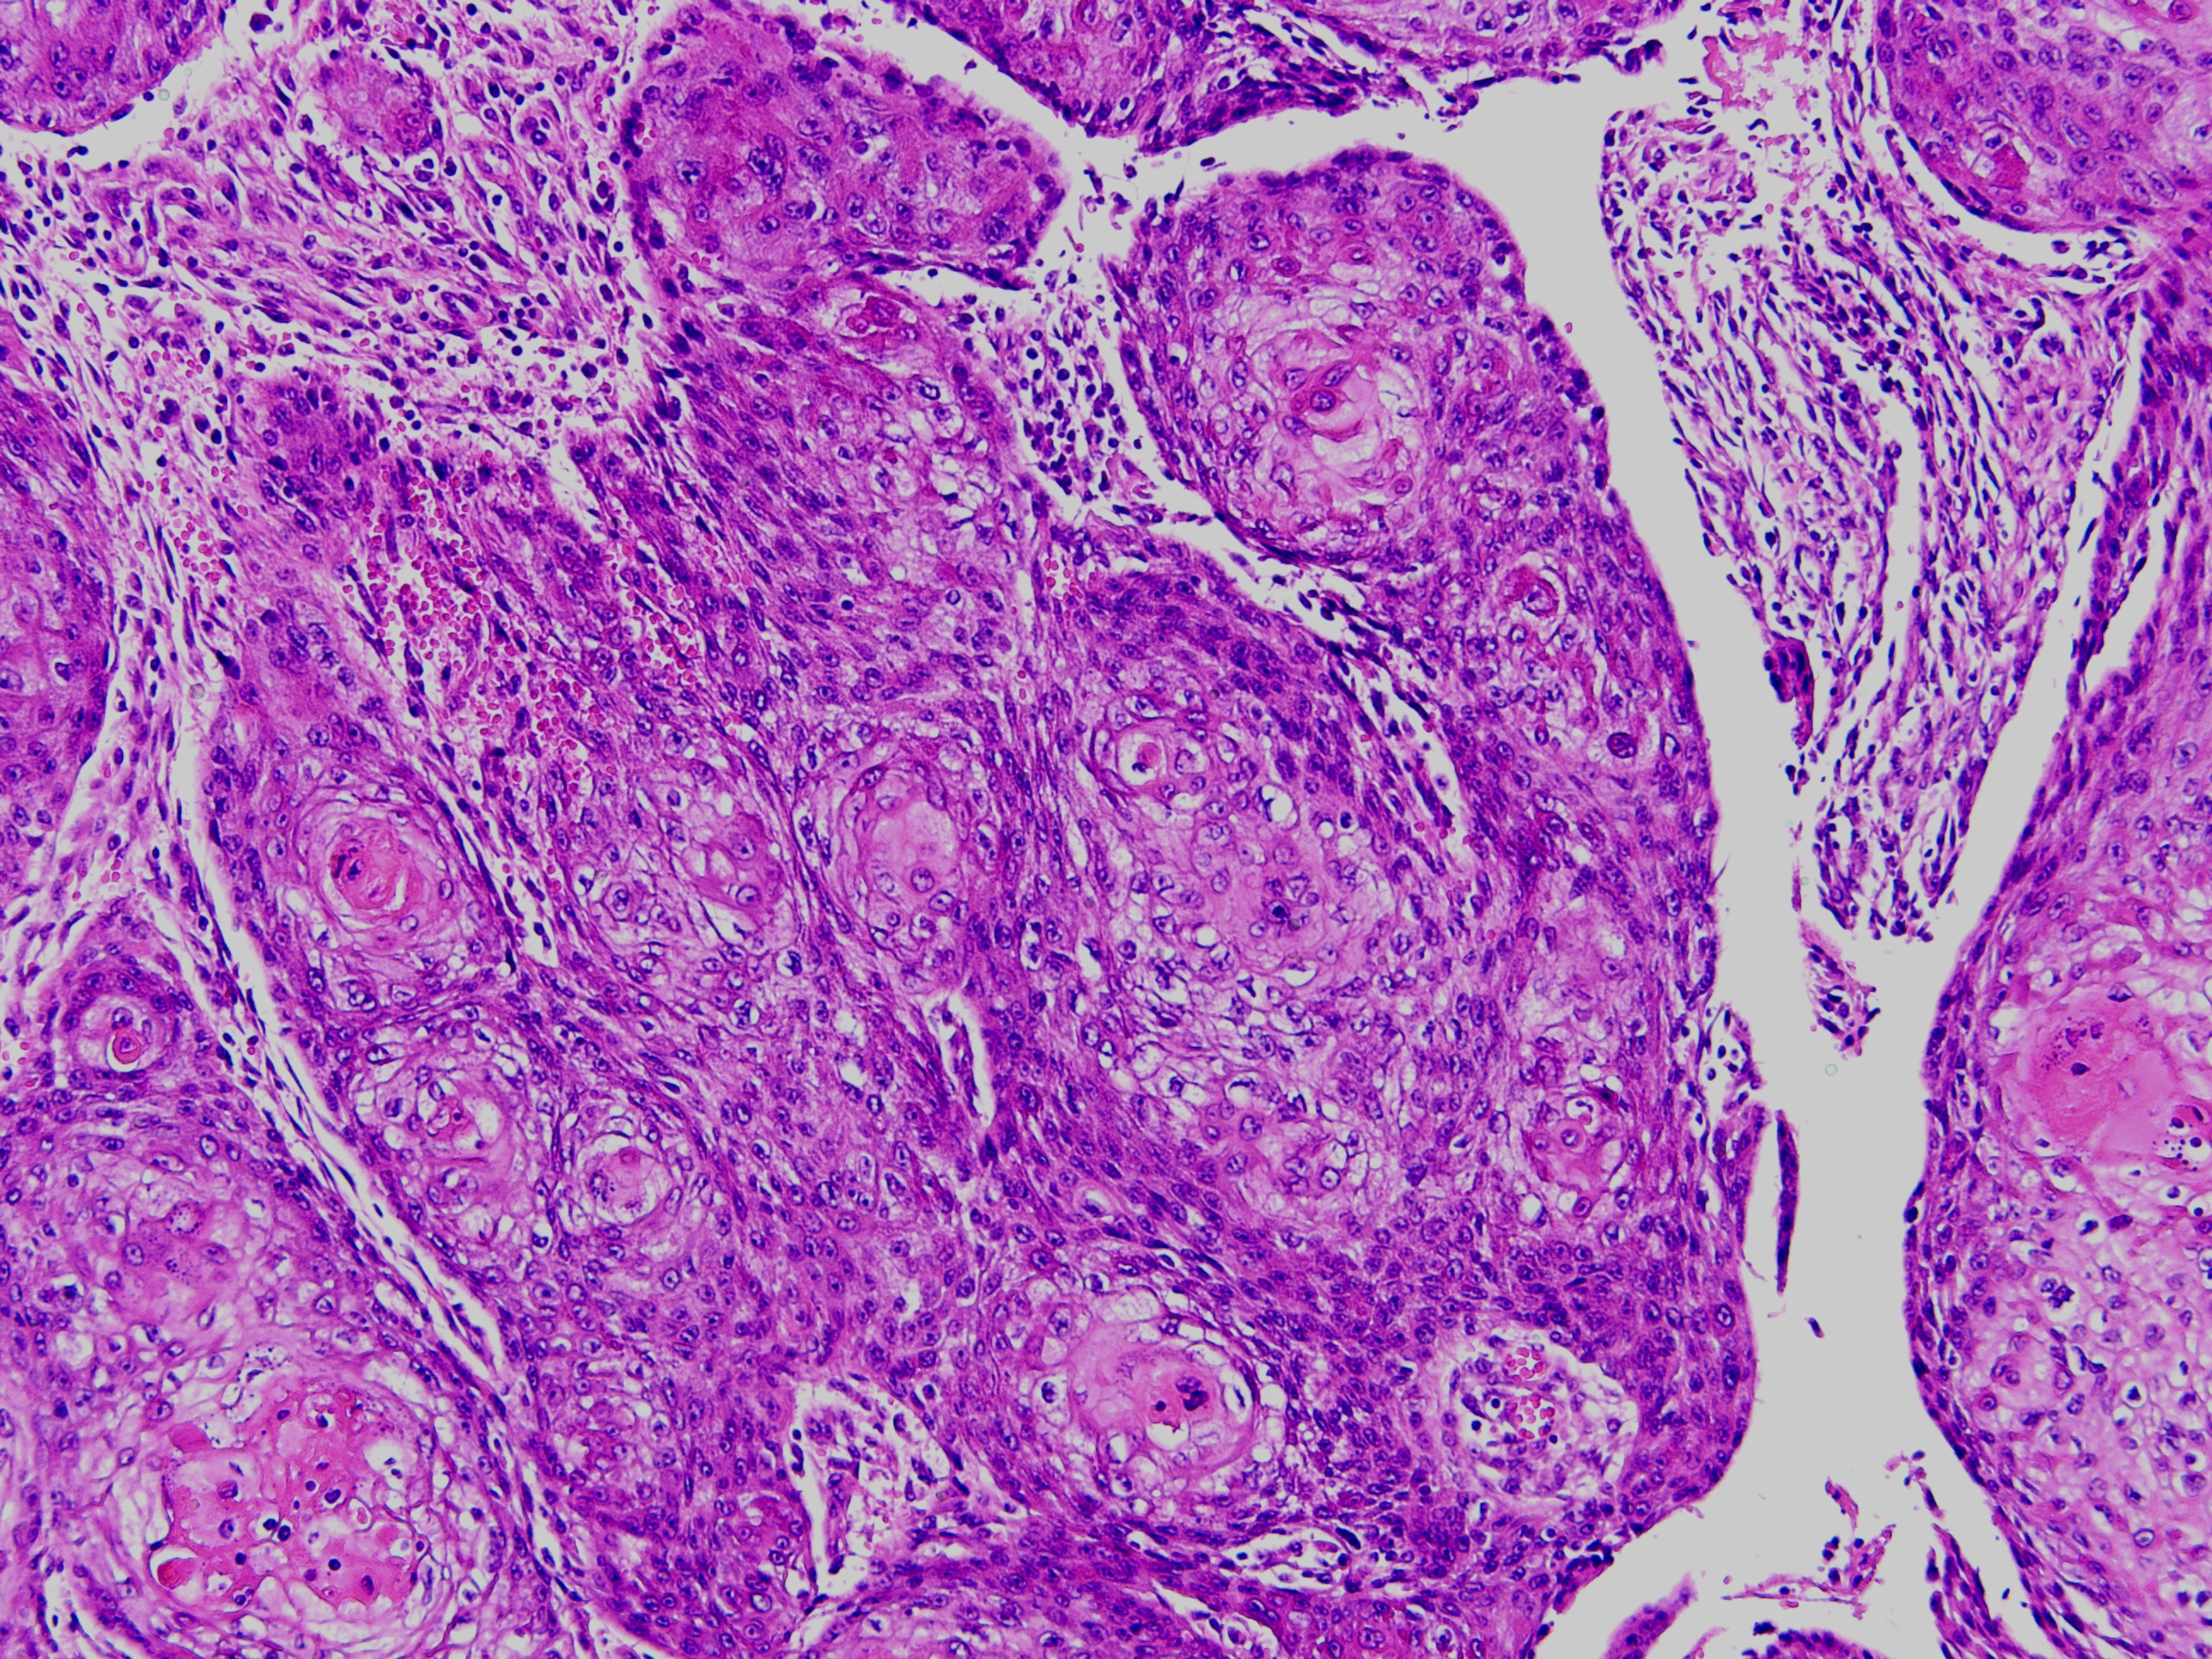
Above: ×100.
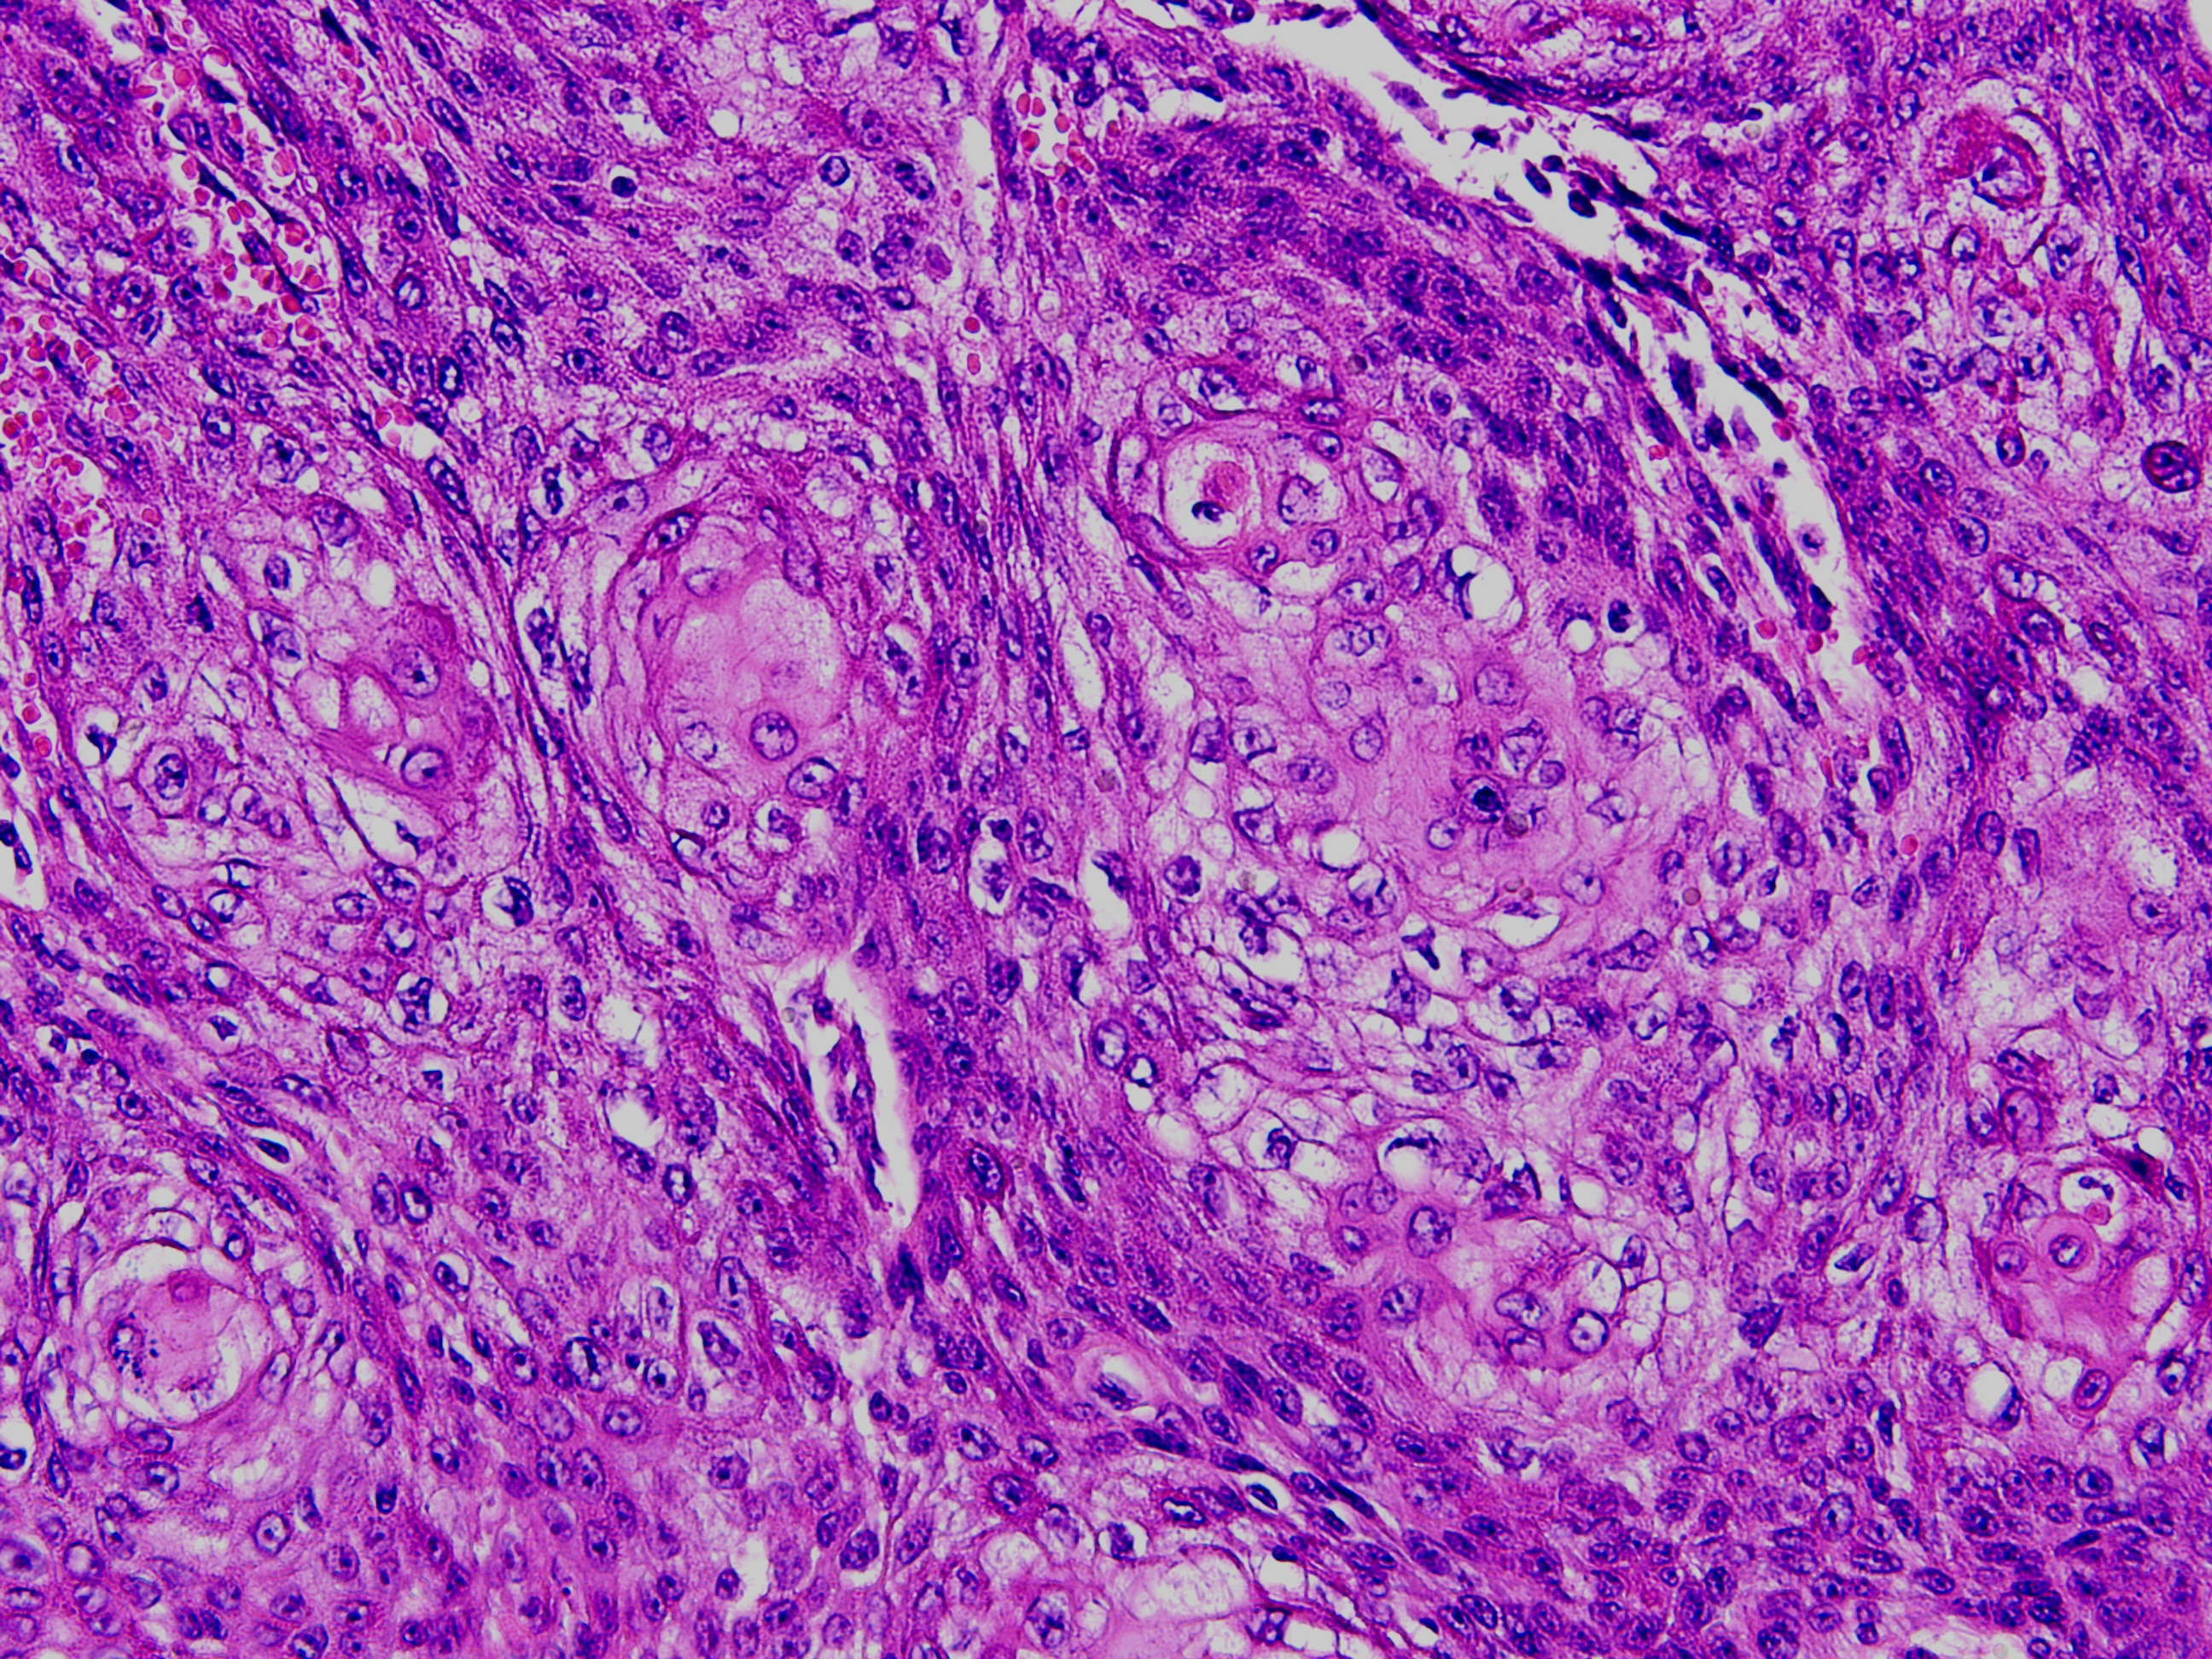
Above: ×200.
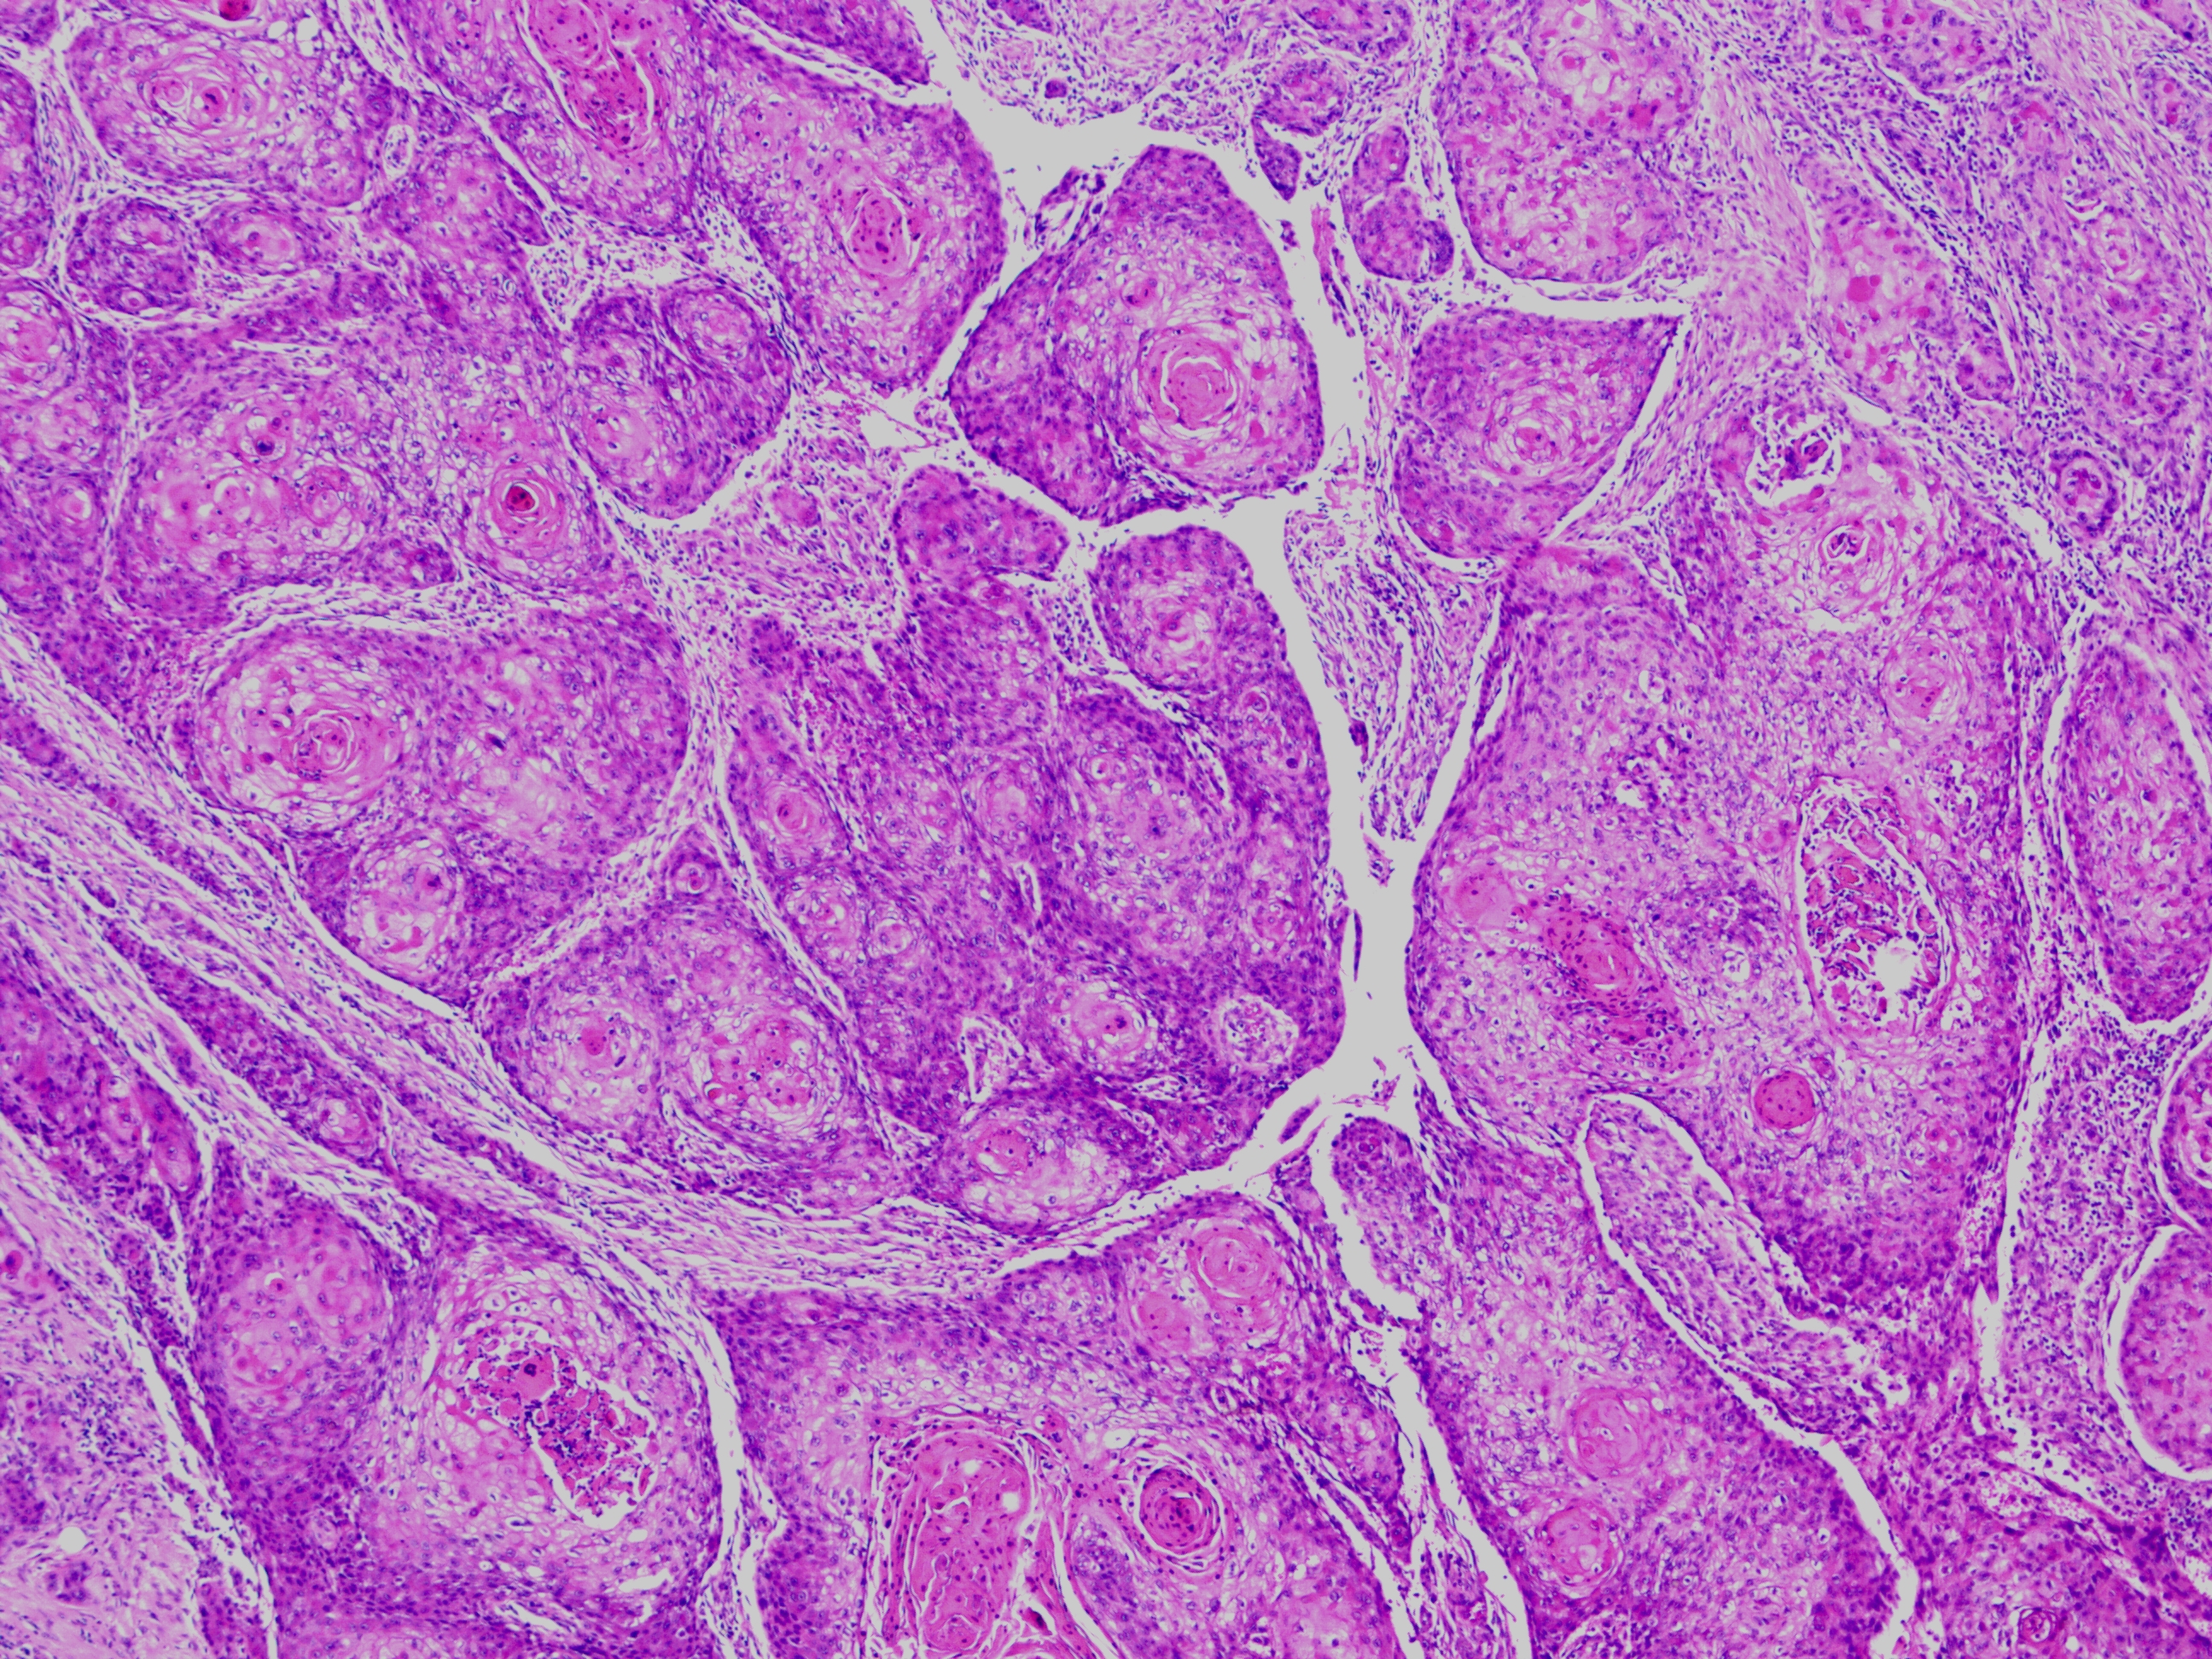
Above: ×40.
Paraffin section from the gingiva or jaw, H&E: three microscope photos from the core of the tumor.
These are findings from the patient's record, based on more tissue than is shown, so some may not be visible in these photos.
The patient's tumor was reported as squamous cell carcinoma (SCC), moderately differentiated. Recorded findings include vascular invasion, perineural invasion and regional lymph node metastasis. The resection margin was recorded as involved by tumor.